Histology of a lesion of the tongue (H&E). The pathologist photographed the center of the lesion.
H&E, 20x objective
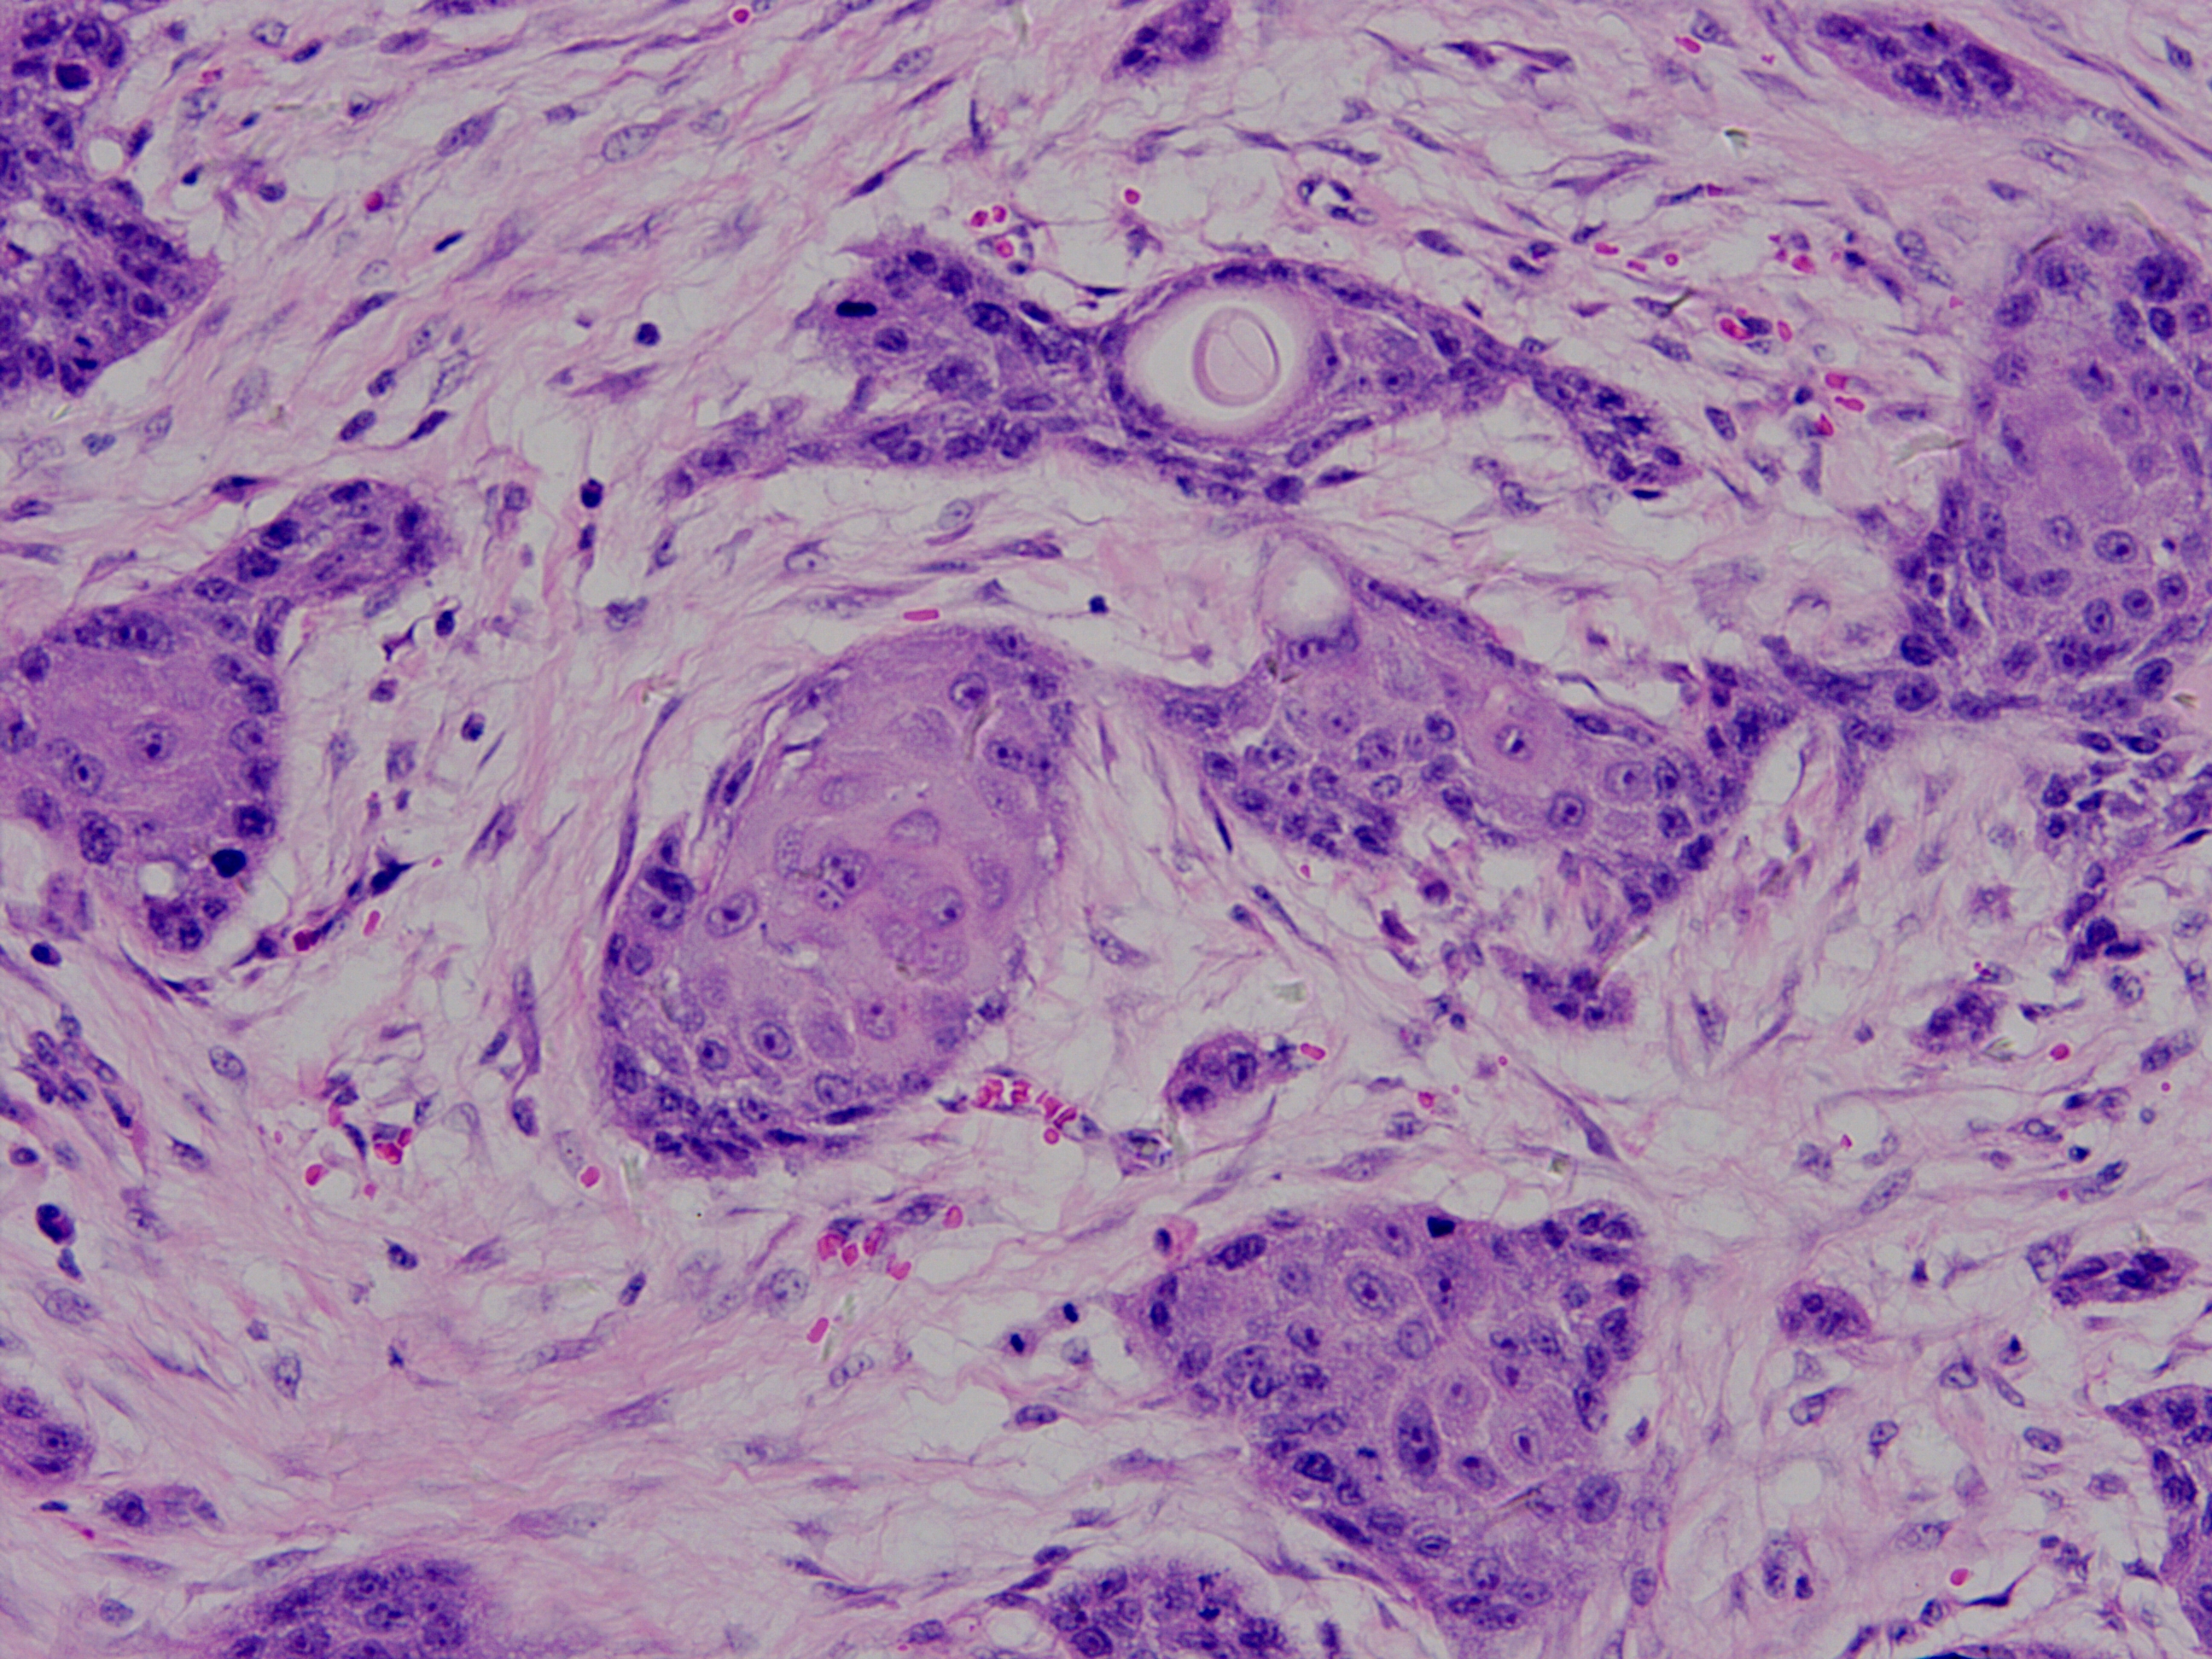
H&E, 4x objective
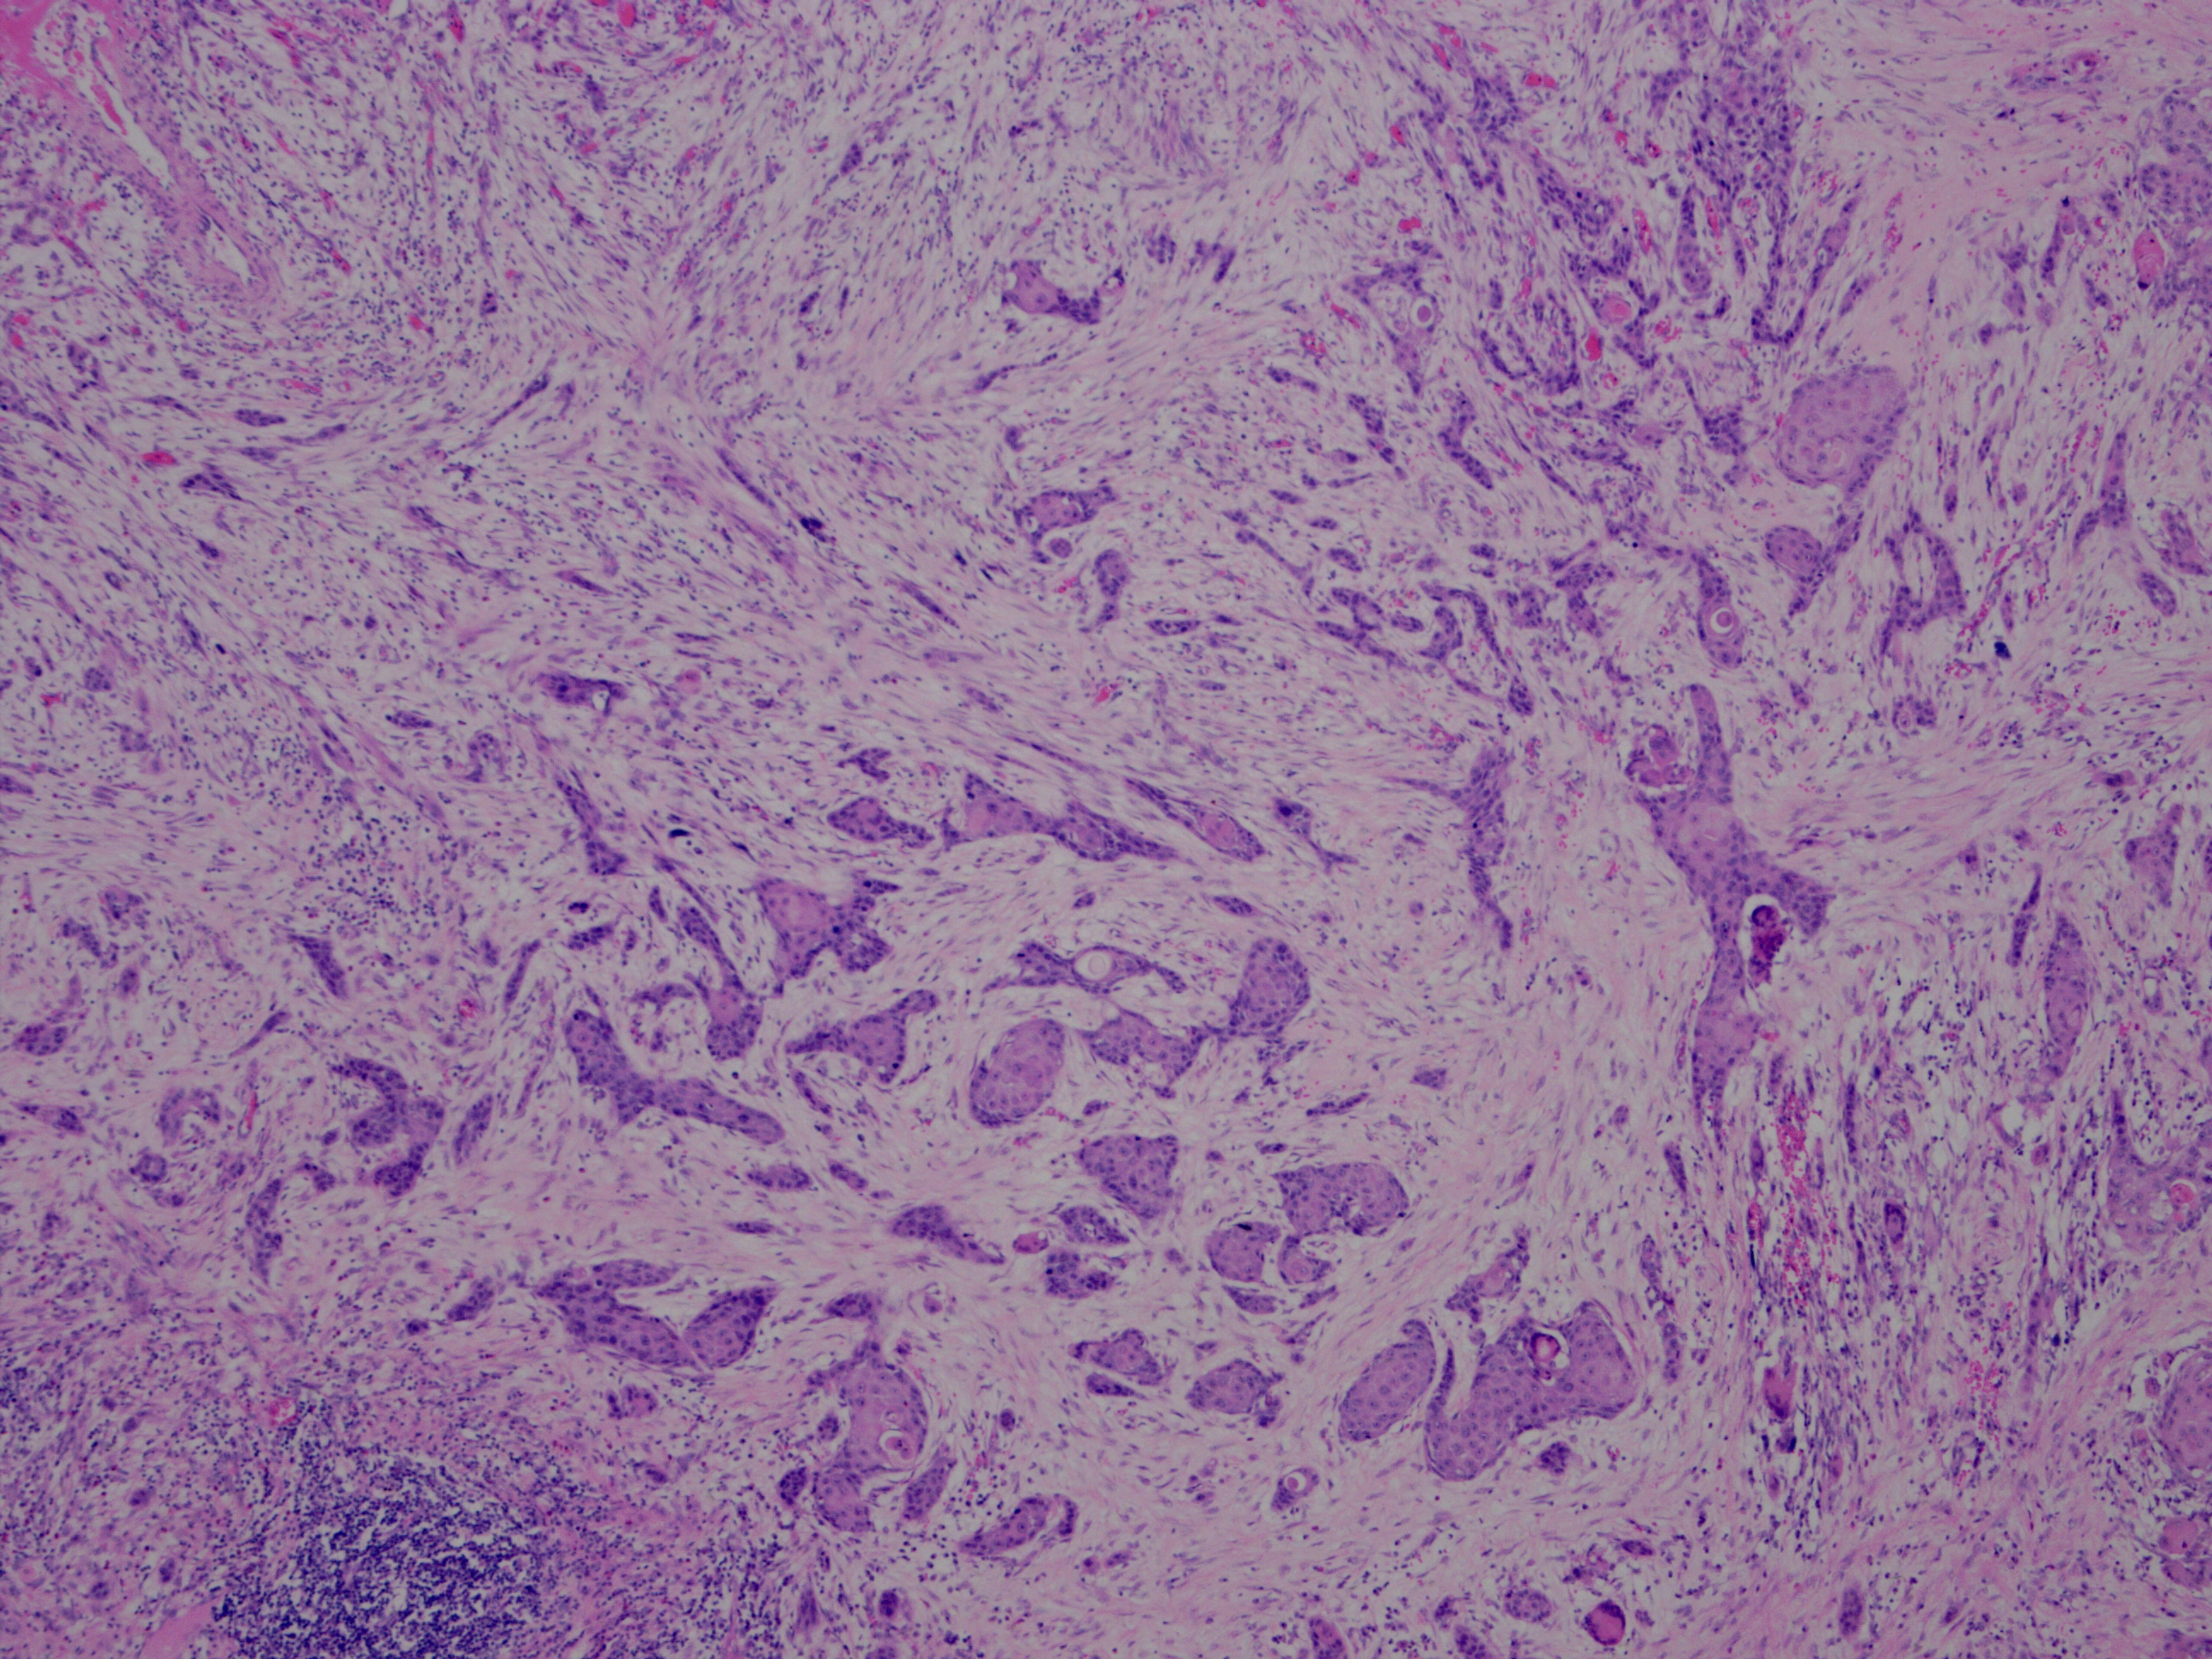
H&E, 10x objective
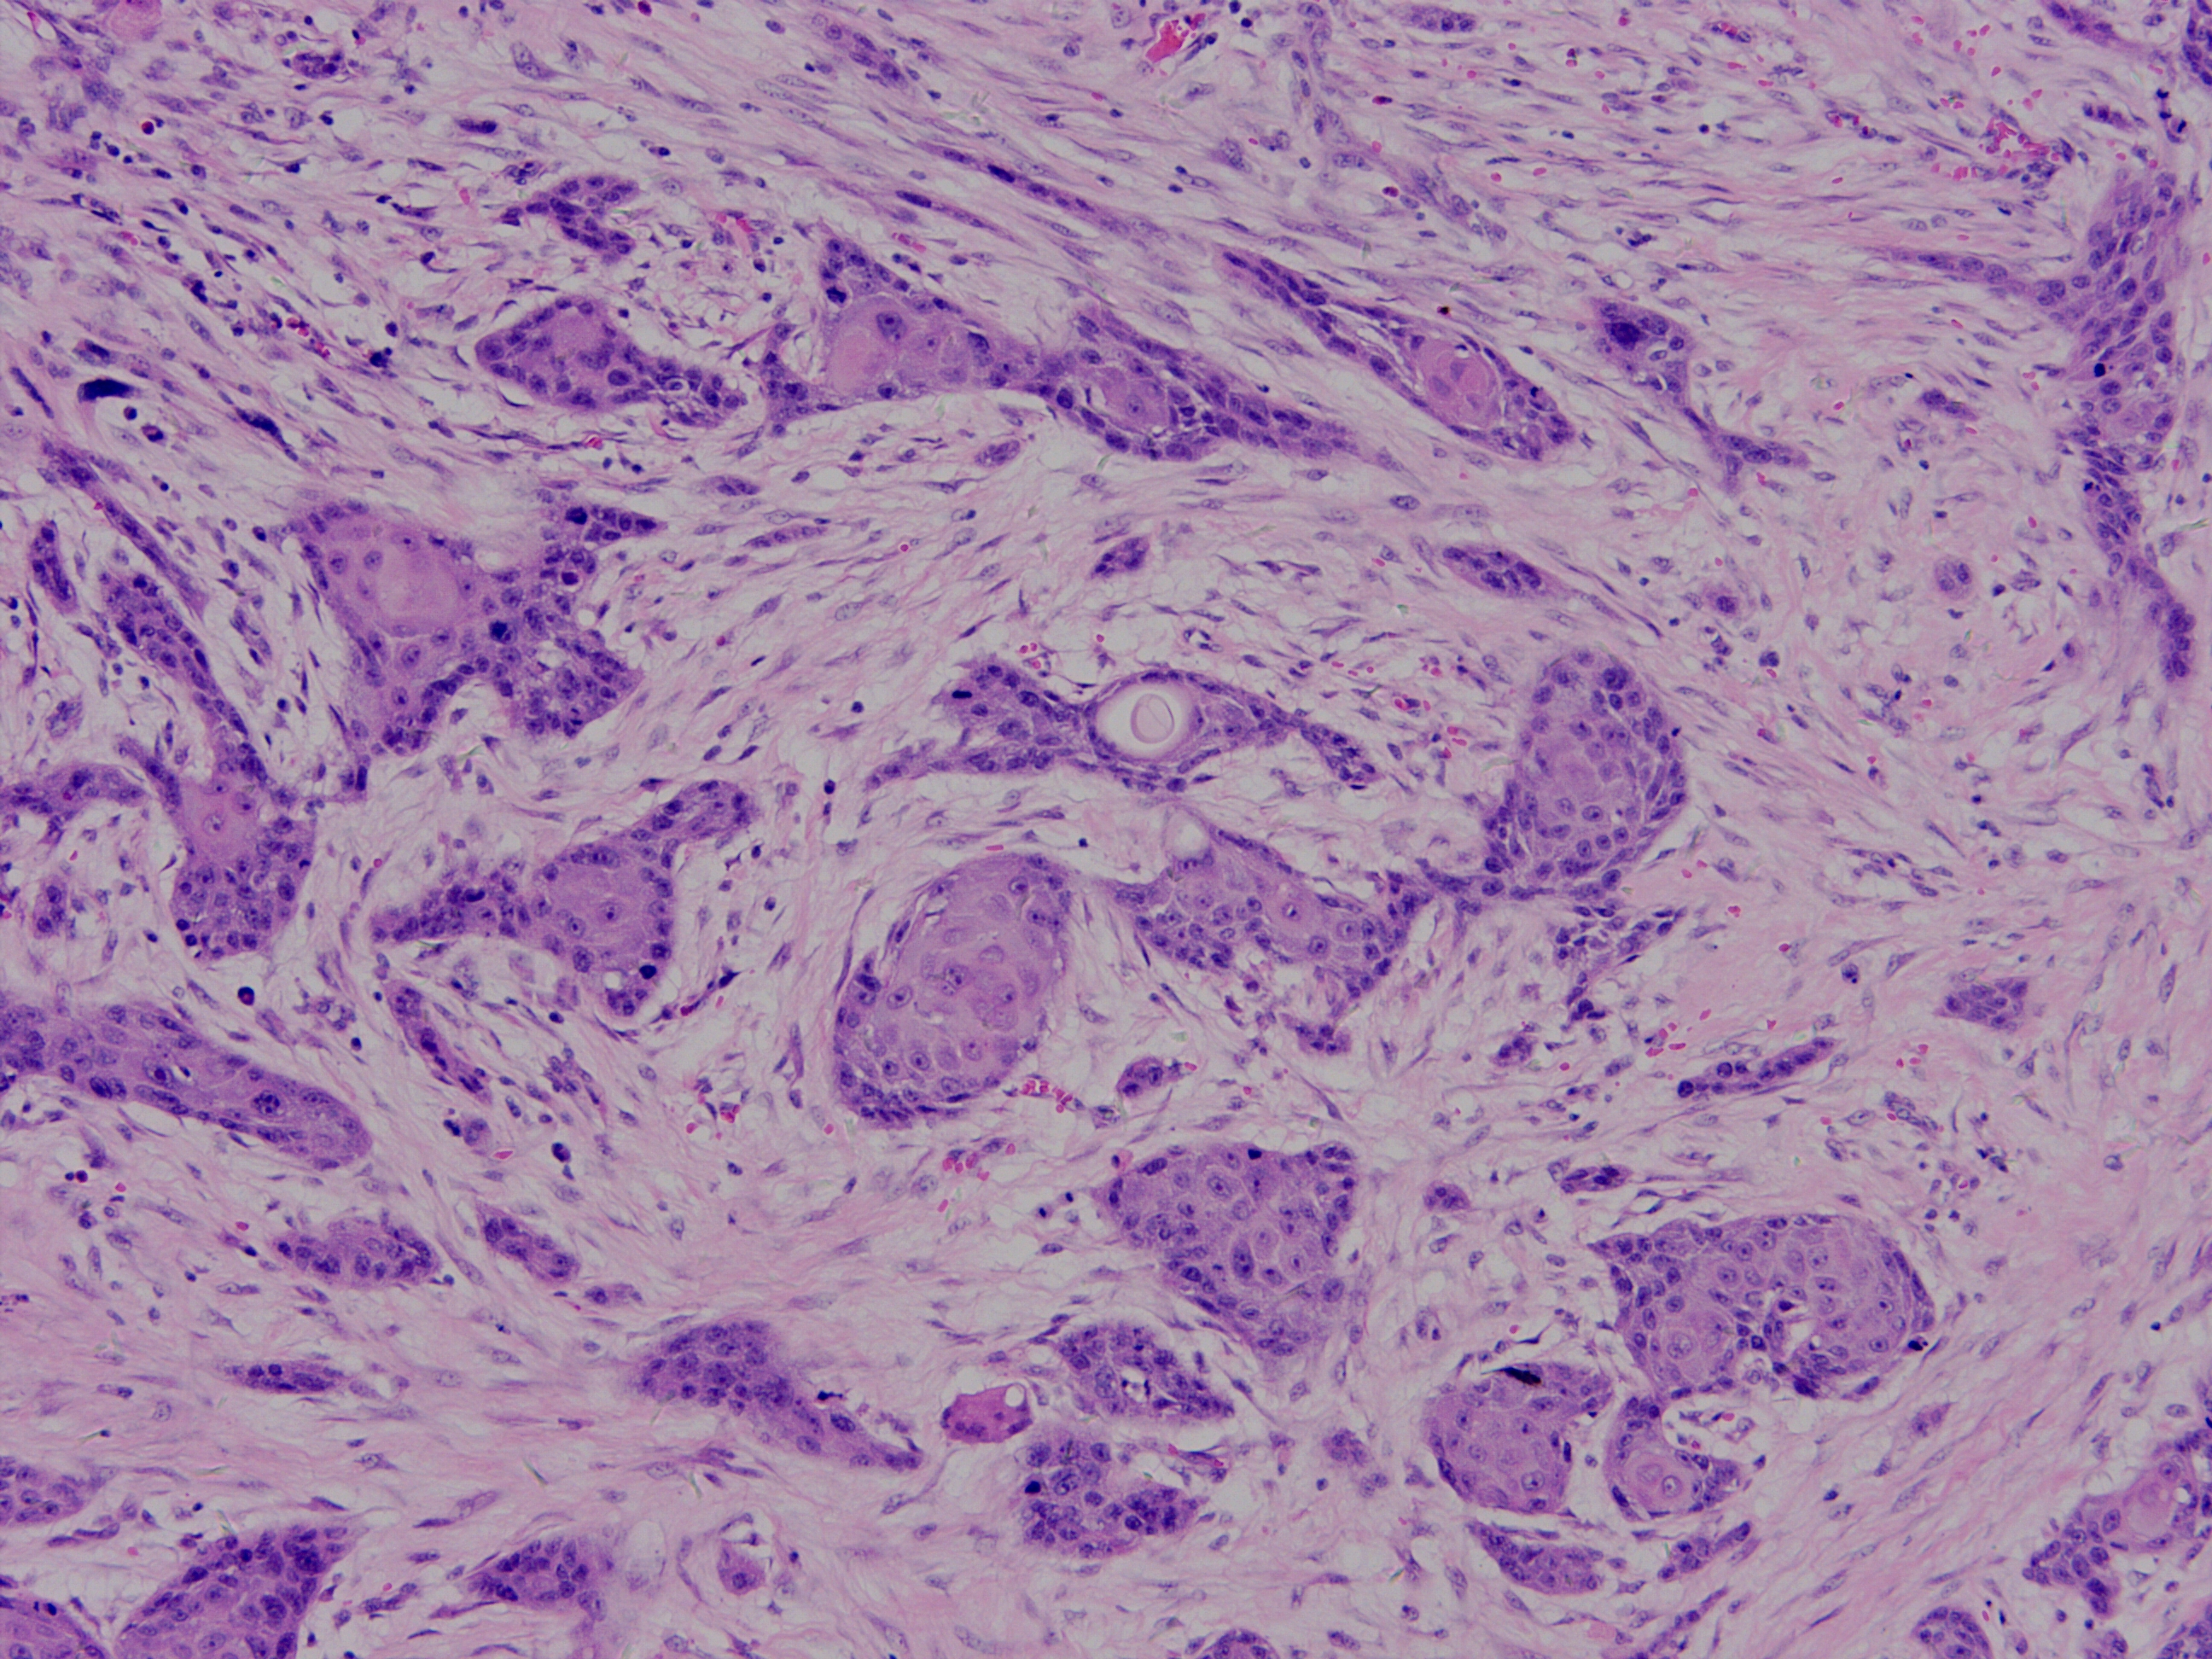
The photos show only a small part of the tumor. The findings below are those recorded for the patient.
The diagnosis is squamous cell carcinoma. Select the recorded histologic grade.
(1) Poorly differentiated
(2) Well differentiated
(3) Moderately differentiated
Answer: (1) Poorly differentiated.
The patient's record lists perineural invasion and regional lymph node metastasis. No evidence of vascular invasion is recorded. The surgical margin was recorded as negative.